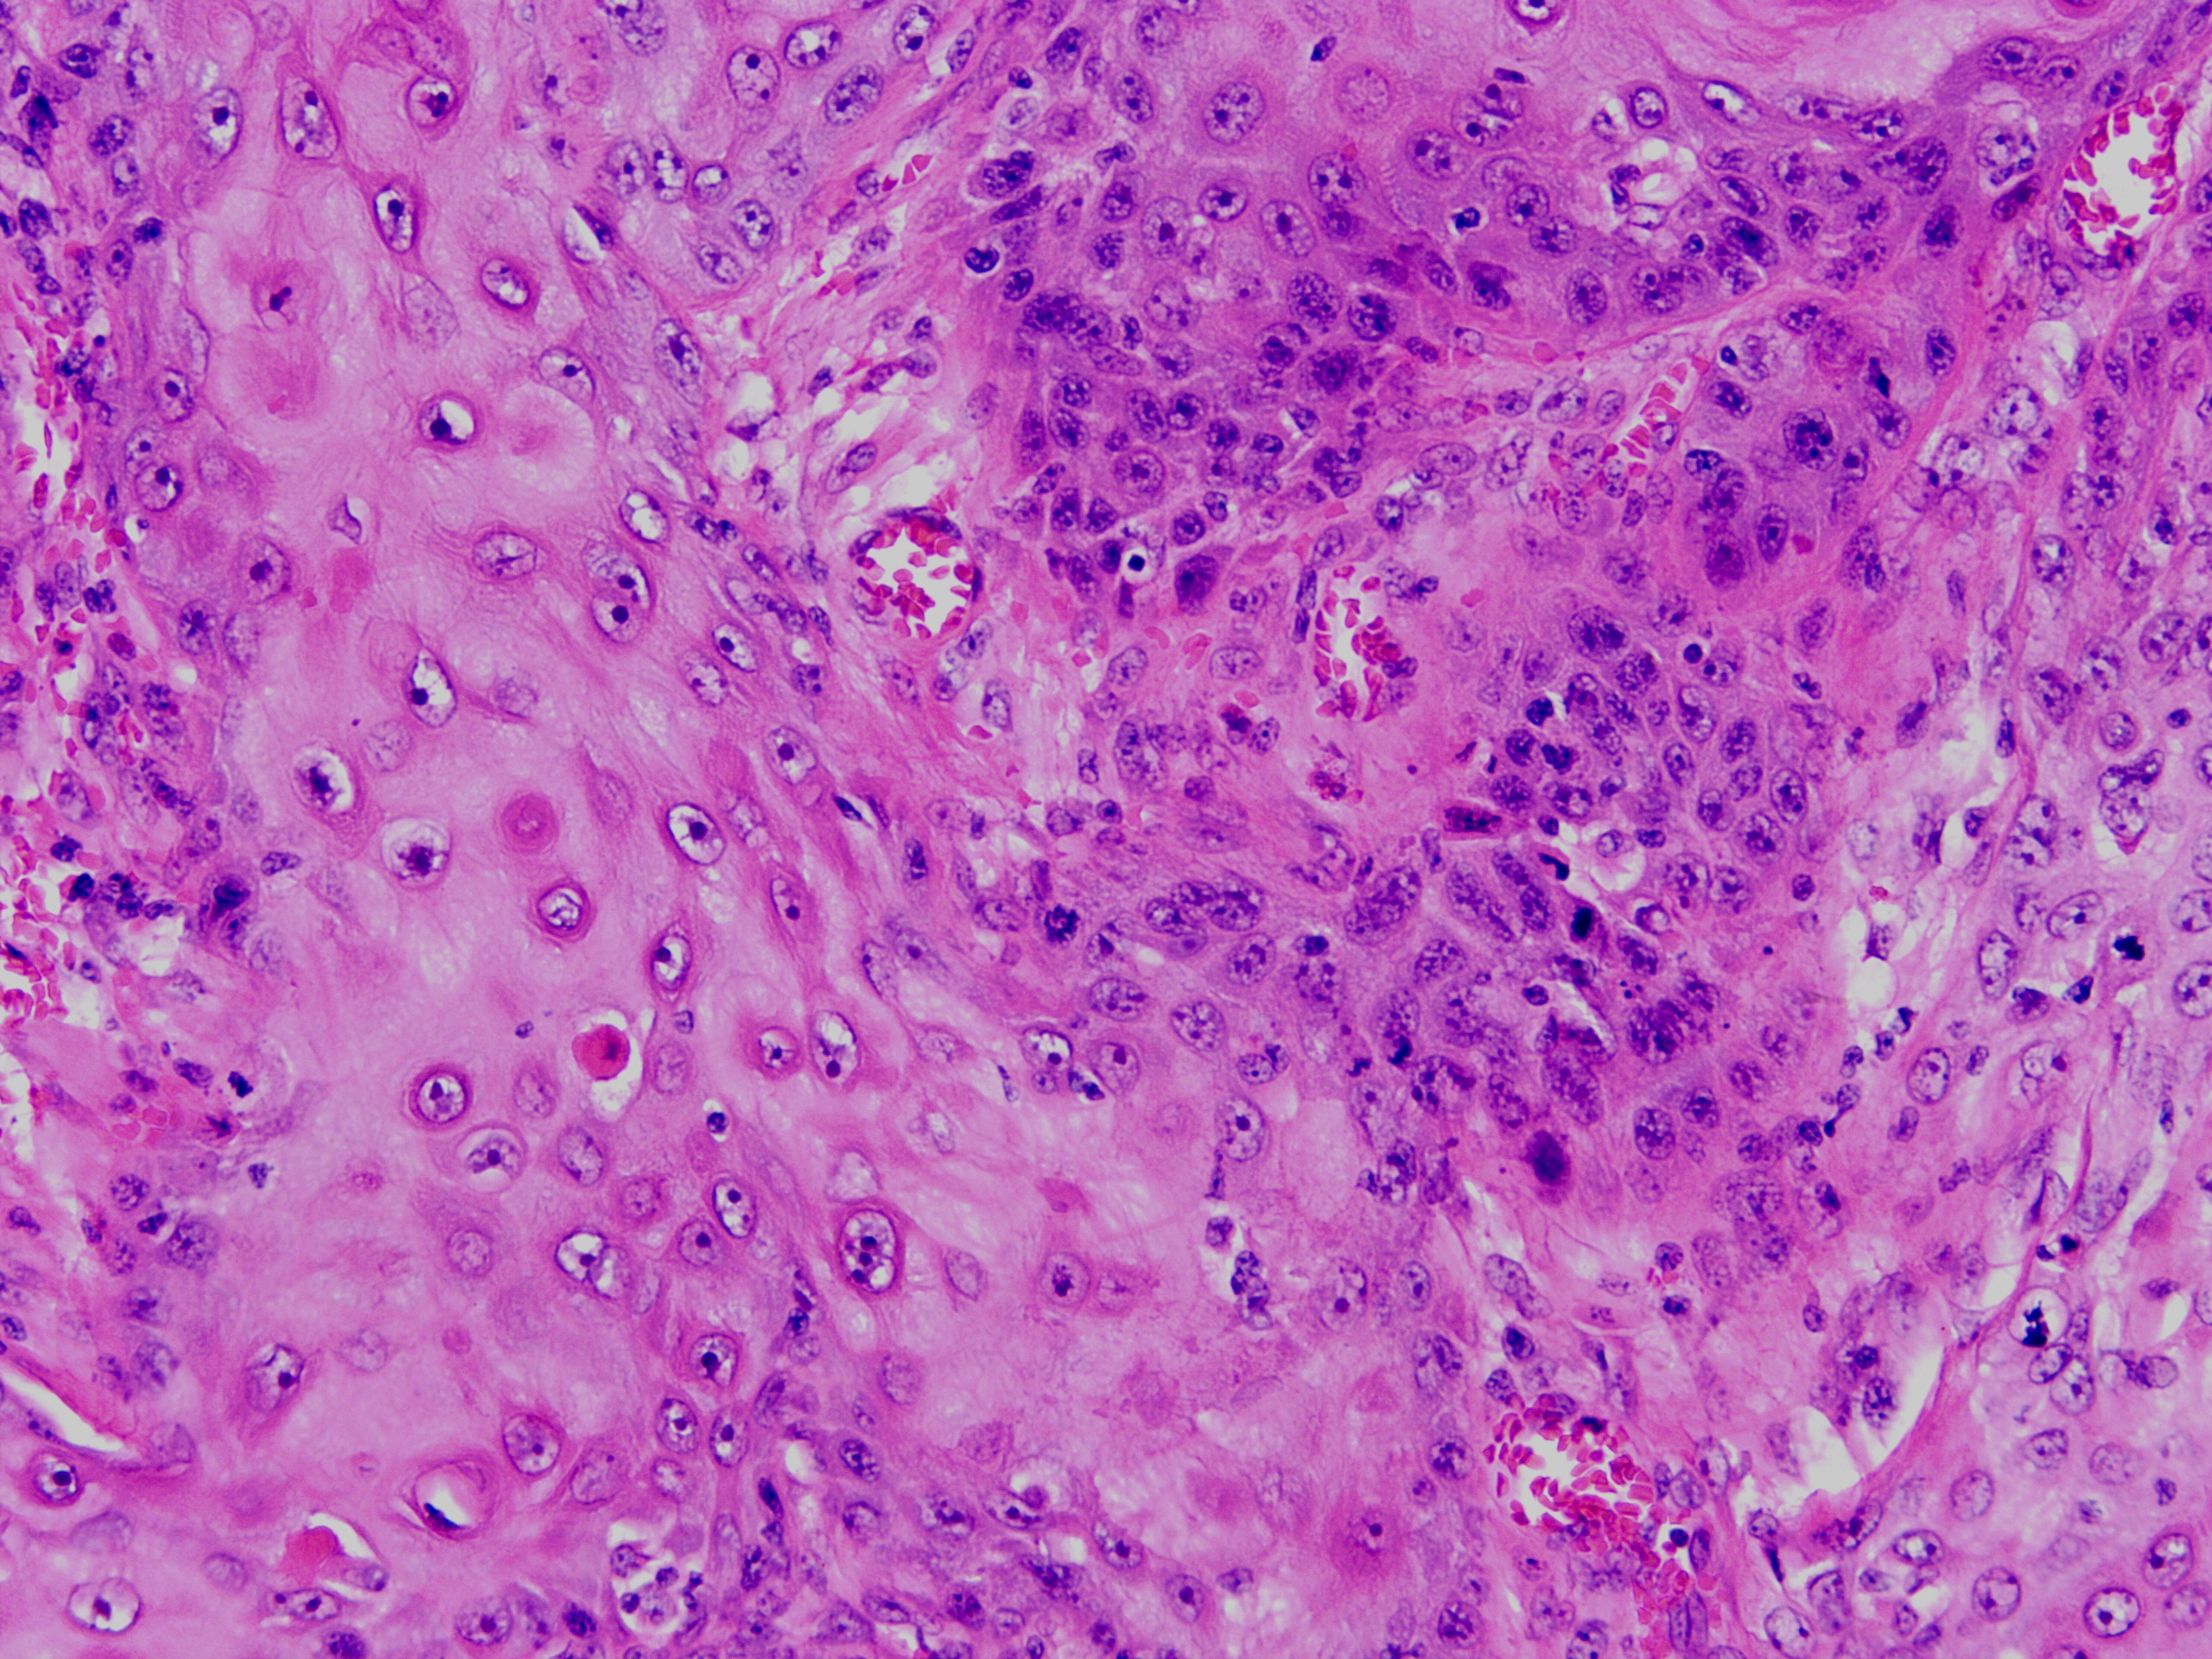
(H&E, original magnification ×200)
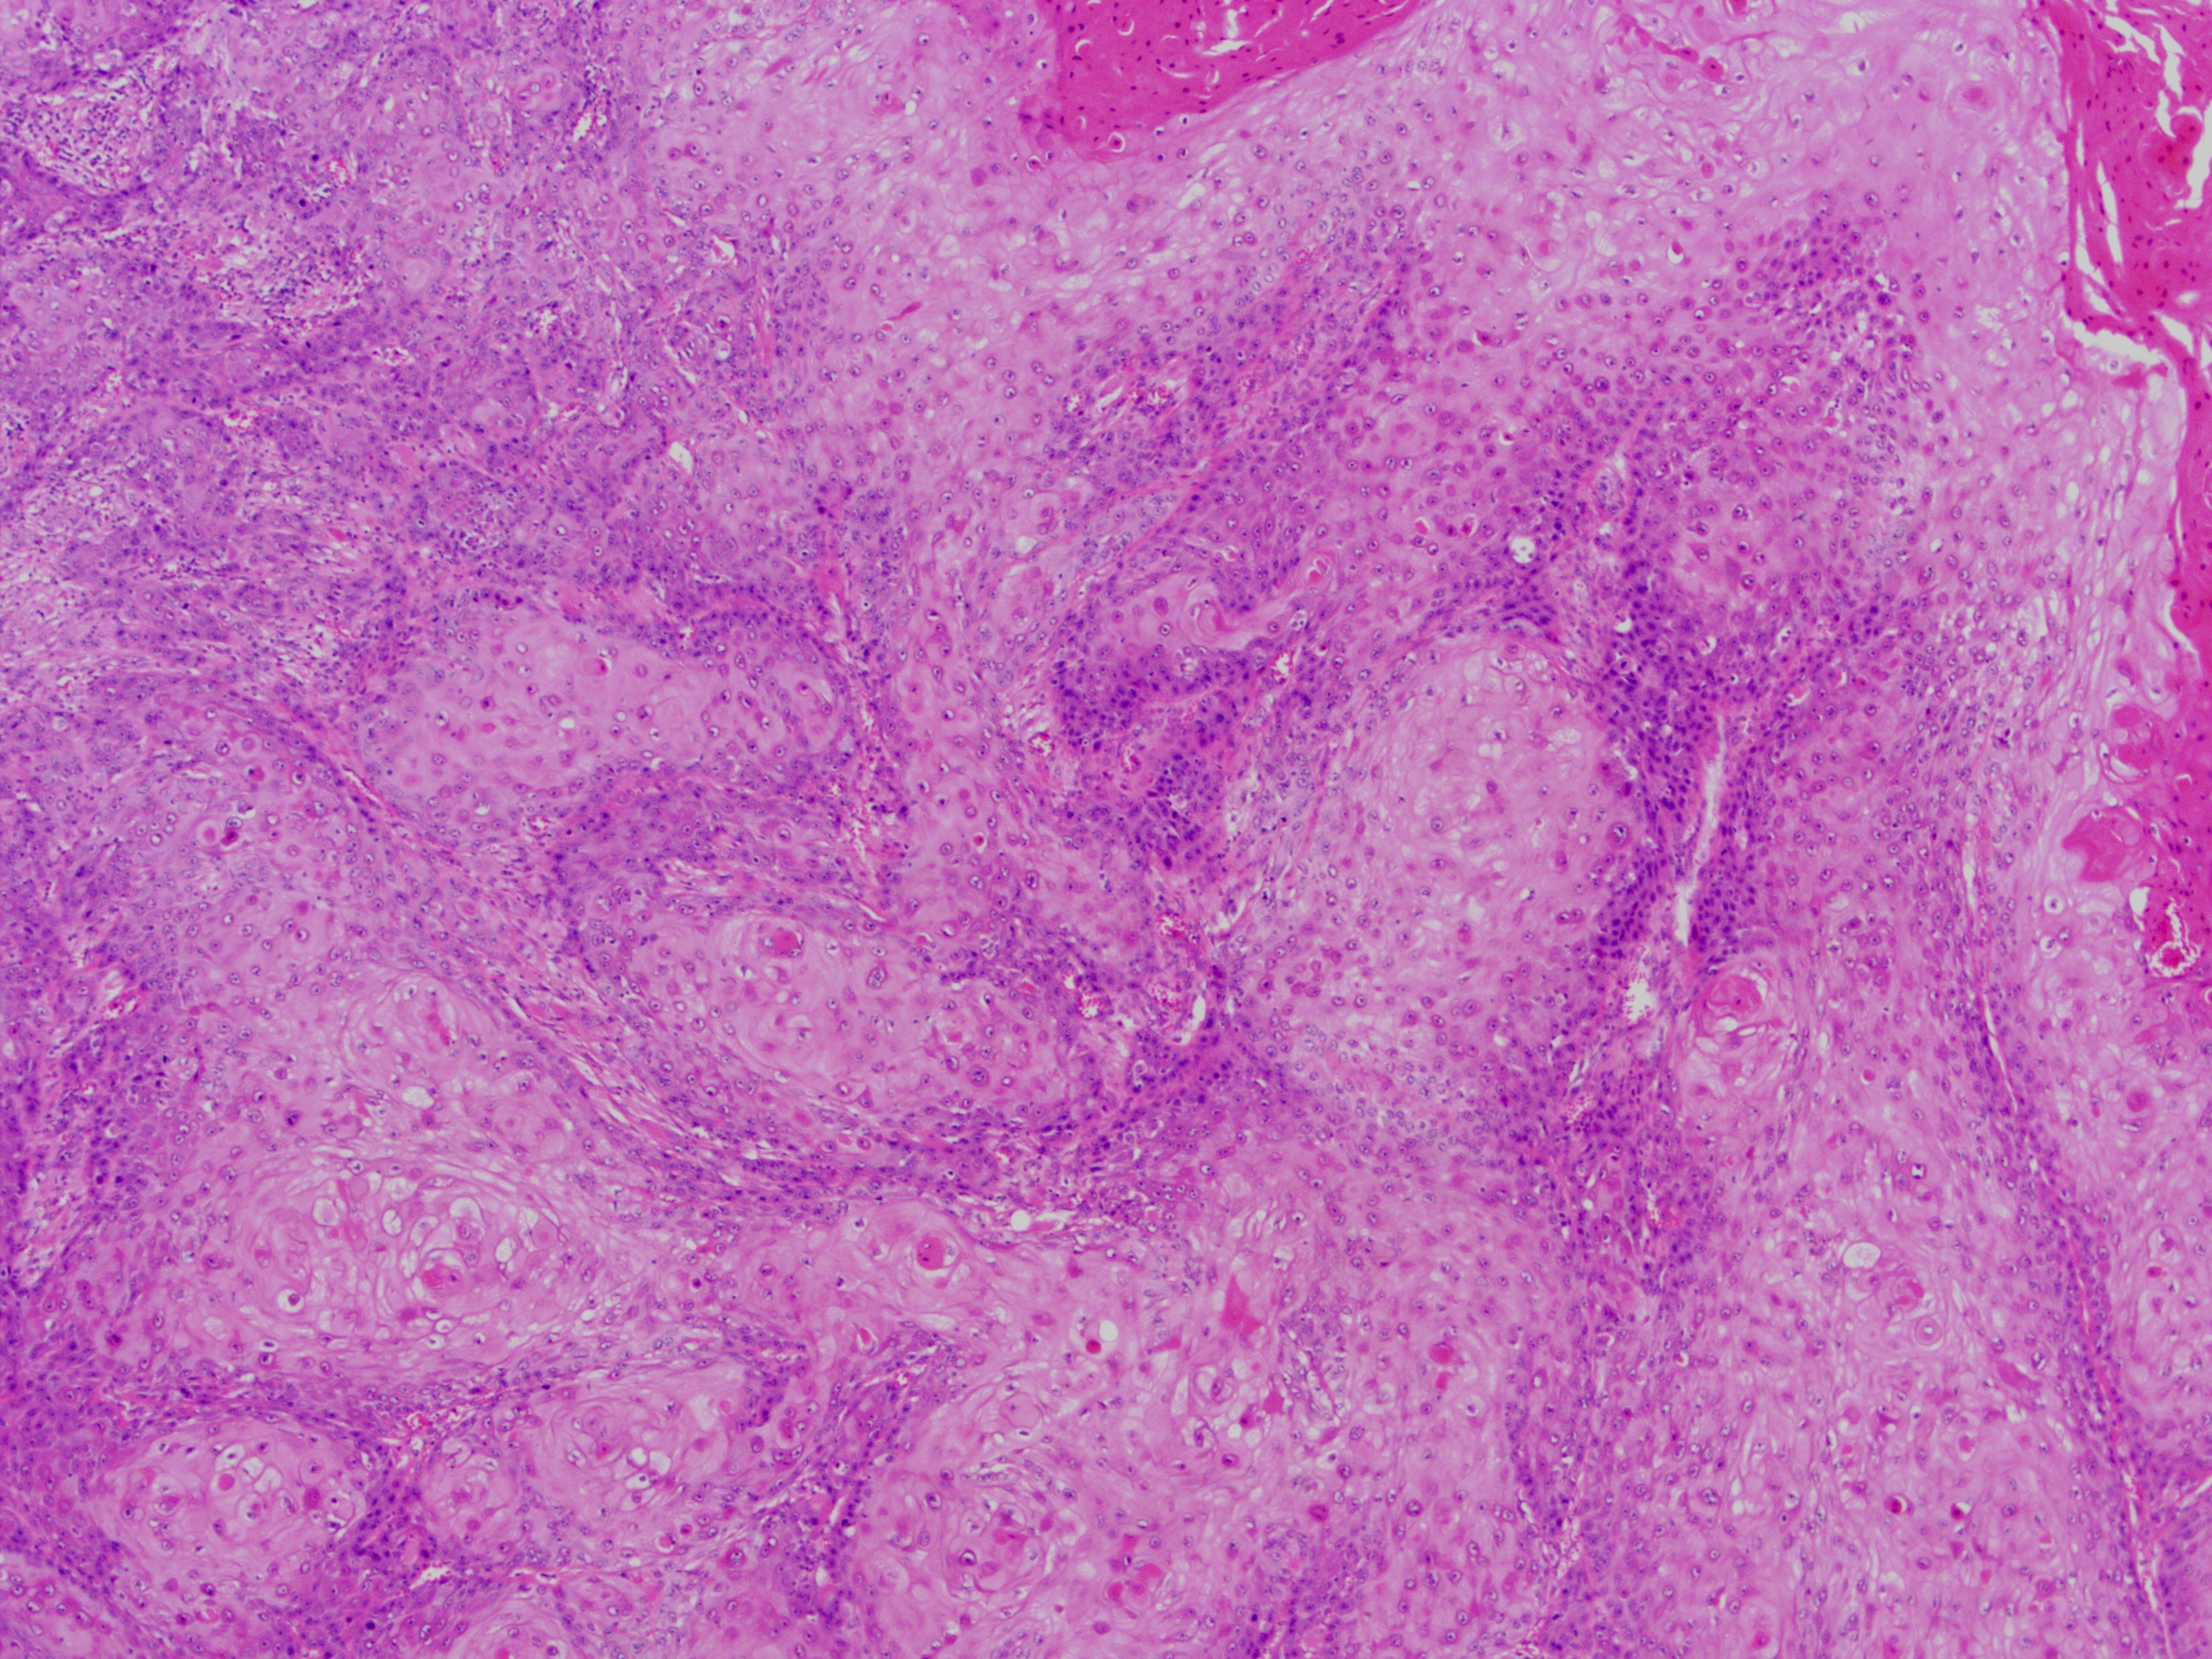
(H&E, original magnification ×40)
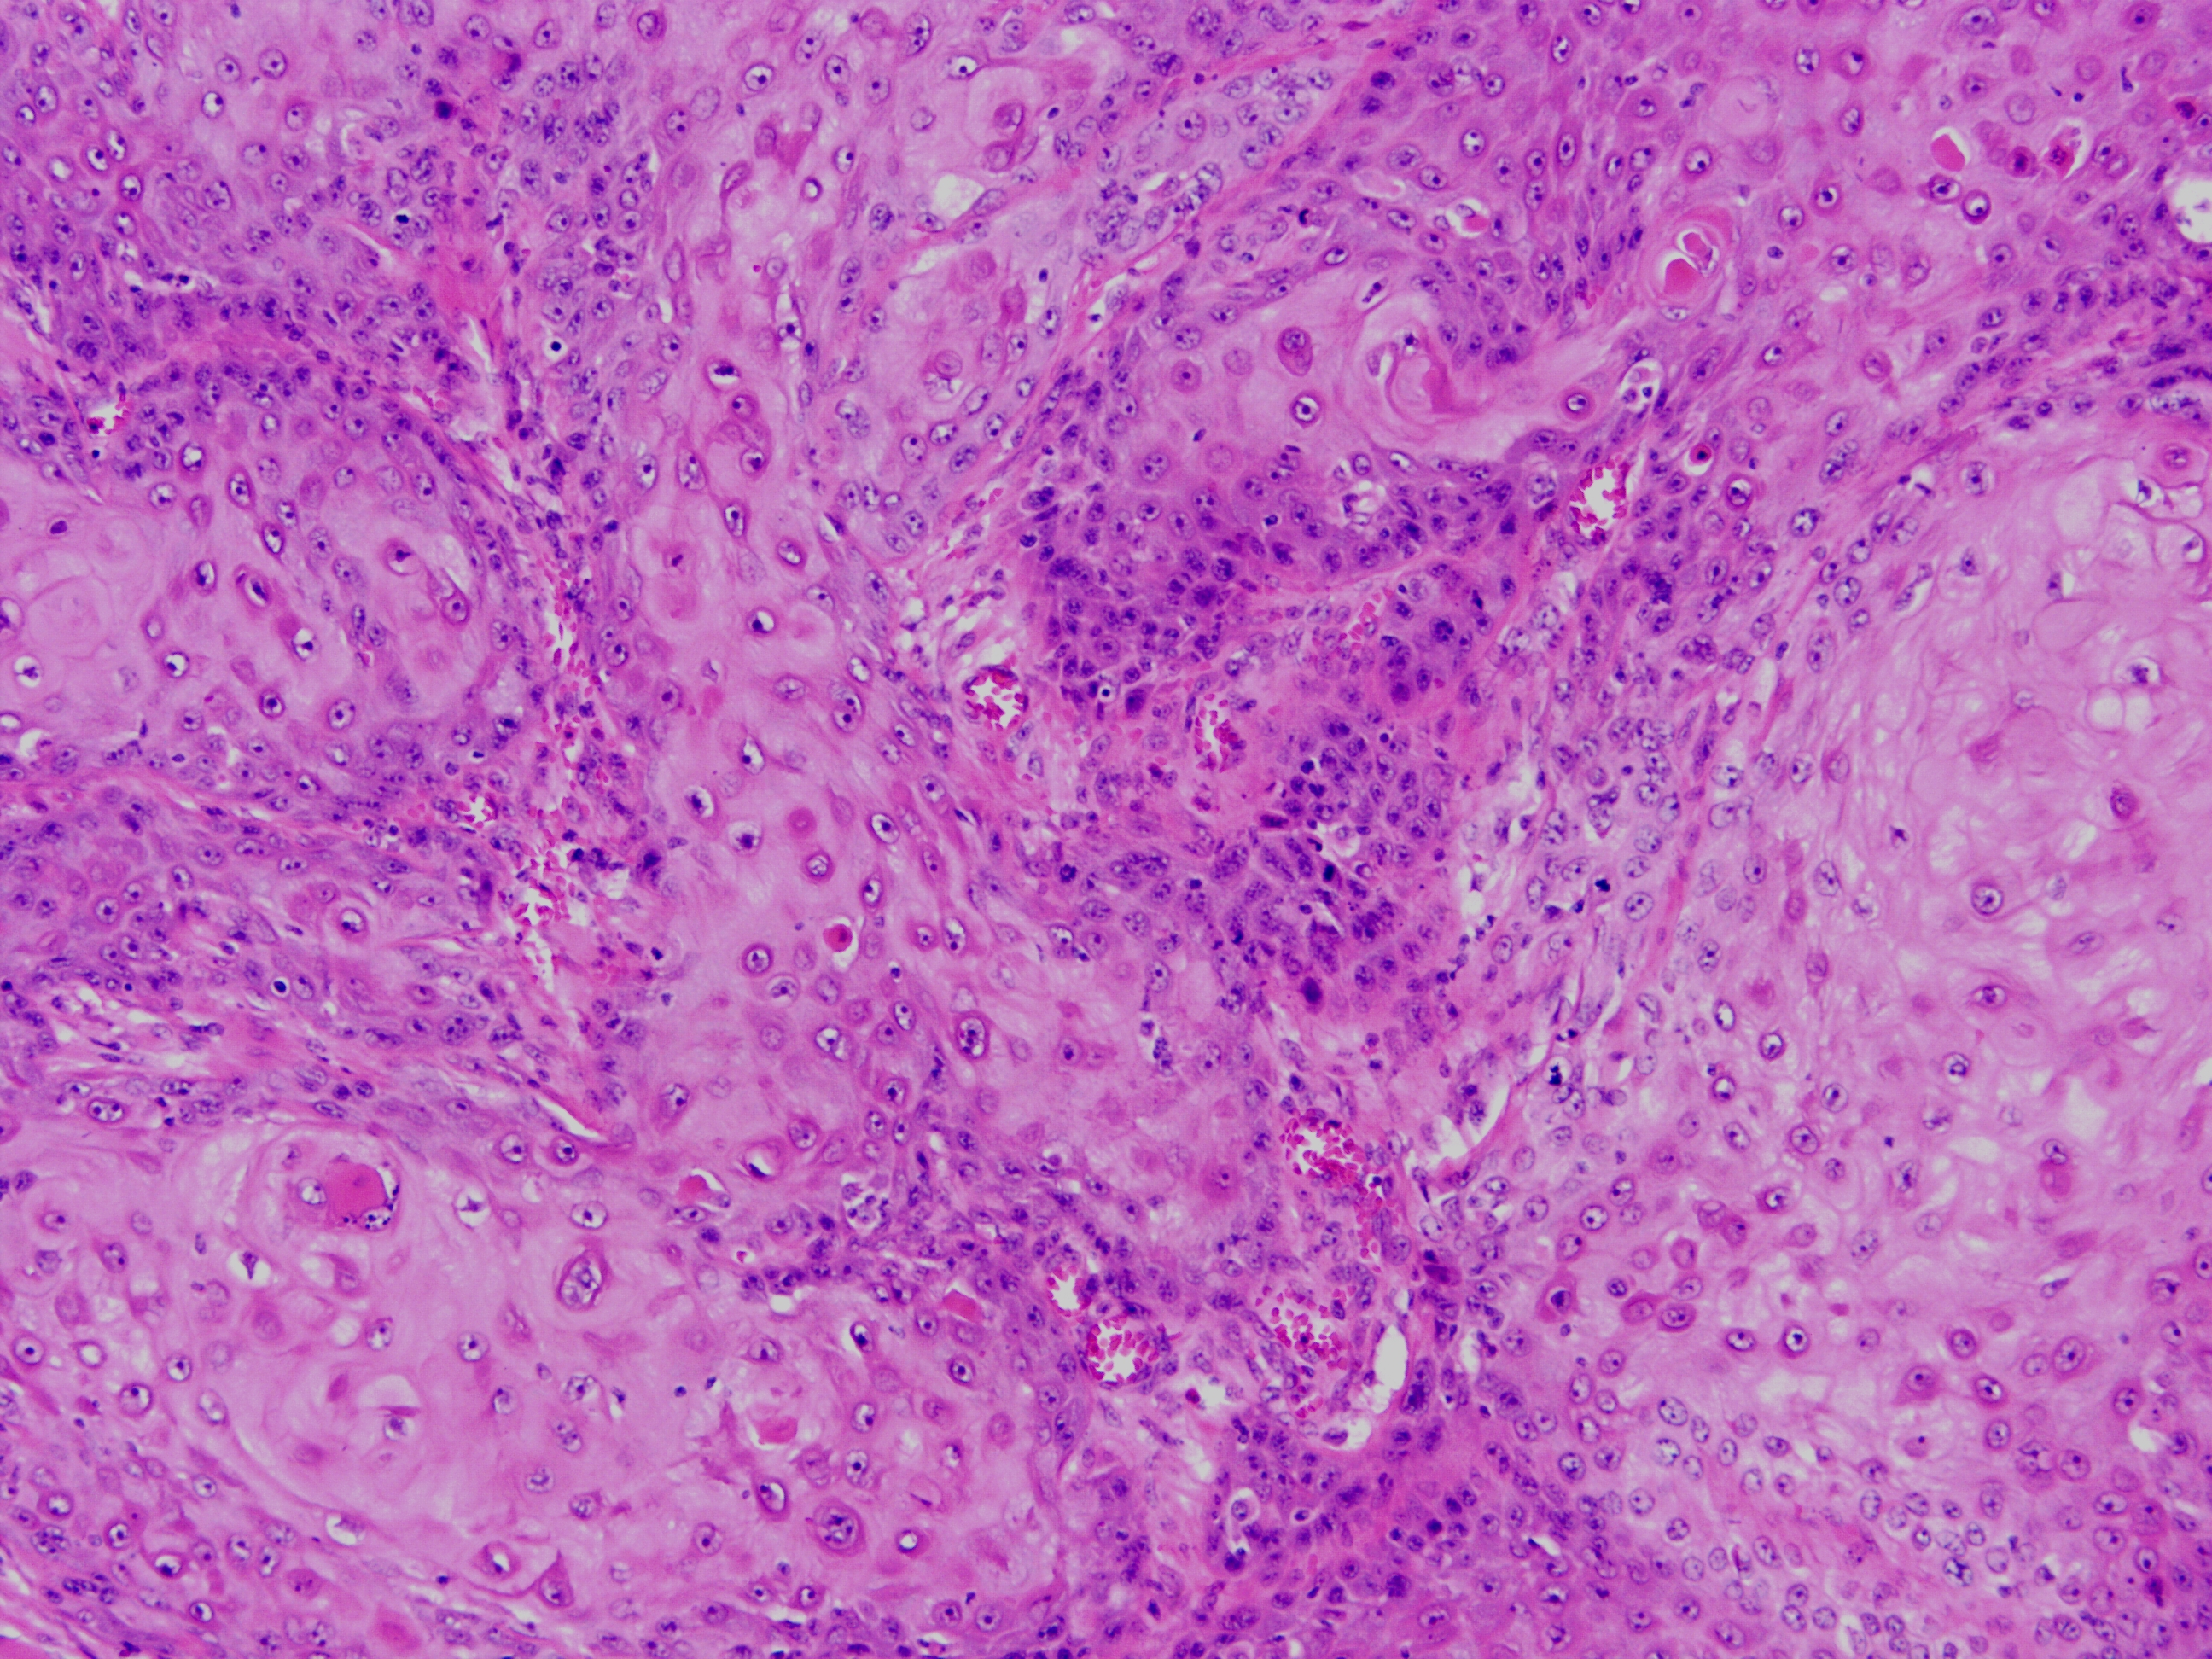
(H&E, original magnification ×100)
Hematoxylin and eosin section from the tongue, with the central part of the tumor photographed through the microscope.
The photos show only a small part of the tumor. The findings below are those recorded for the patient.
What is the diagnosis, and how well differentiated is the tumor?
Moderately differentiated squamous cell carcinoma (G2).
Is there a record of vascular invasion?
No, none was recorded.
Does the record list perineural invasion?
No, none was recorded.
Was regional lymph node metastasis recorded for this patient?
Yes.
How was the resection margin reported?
Clear of tumor.